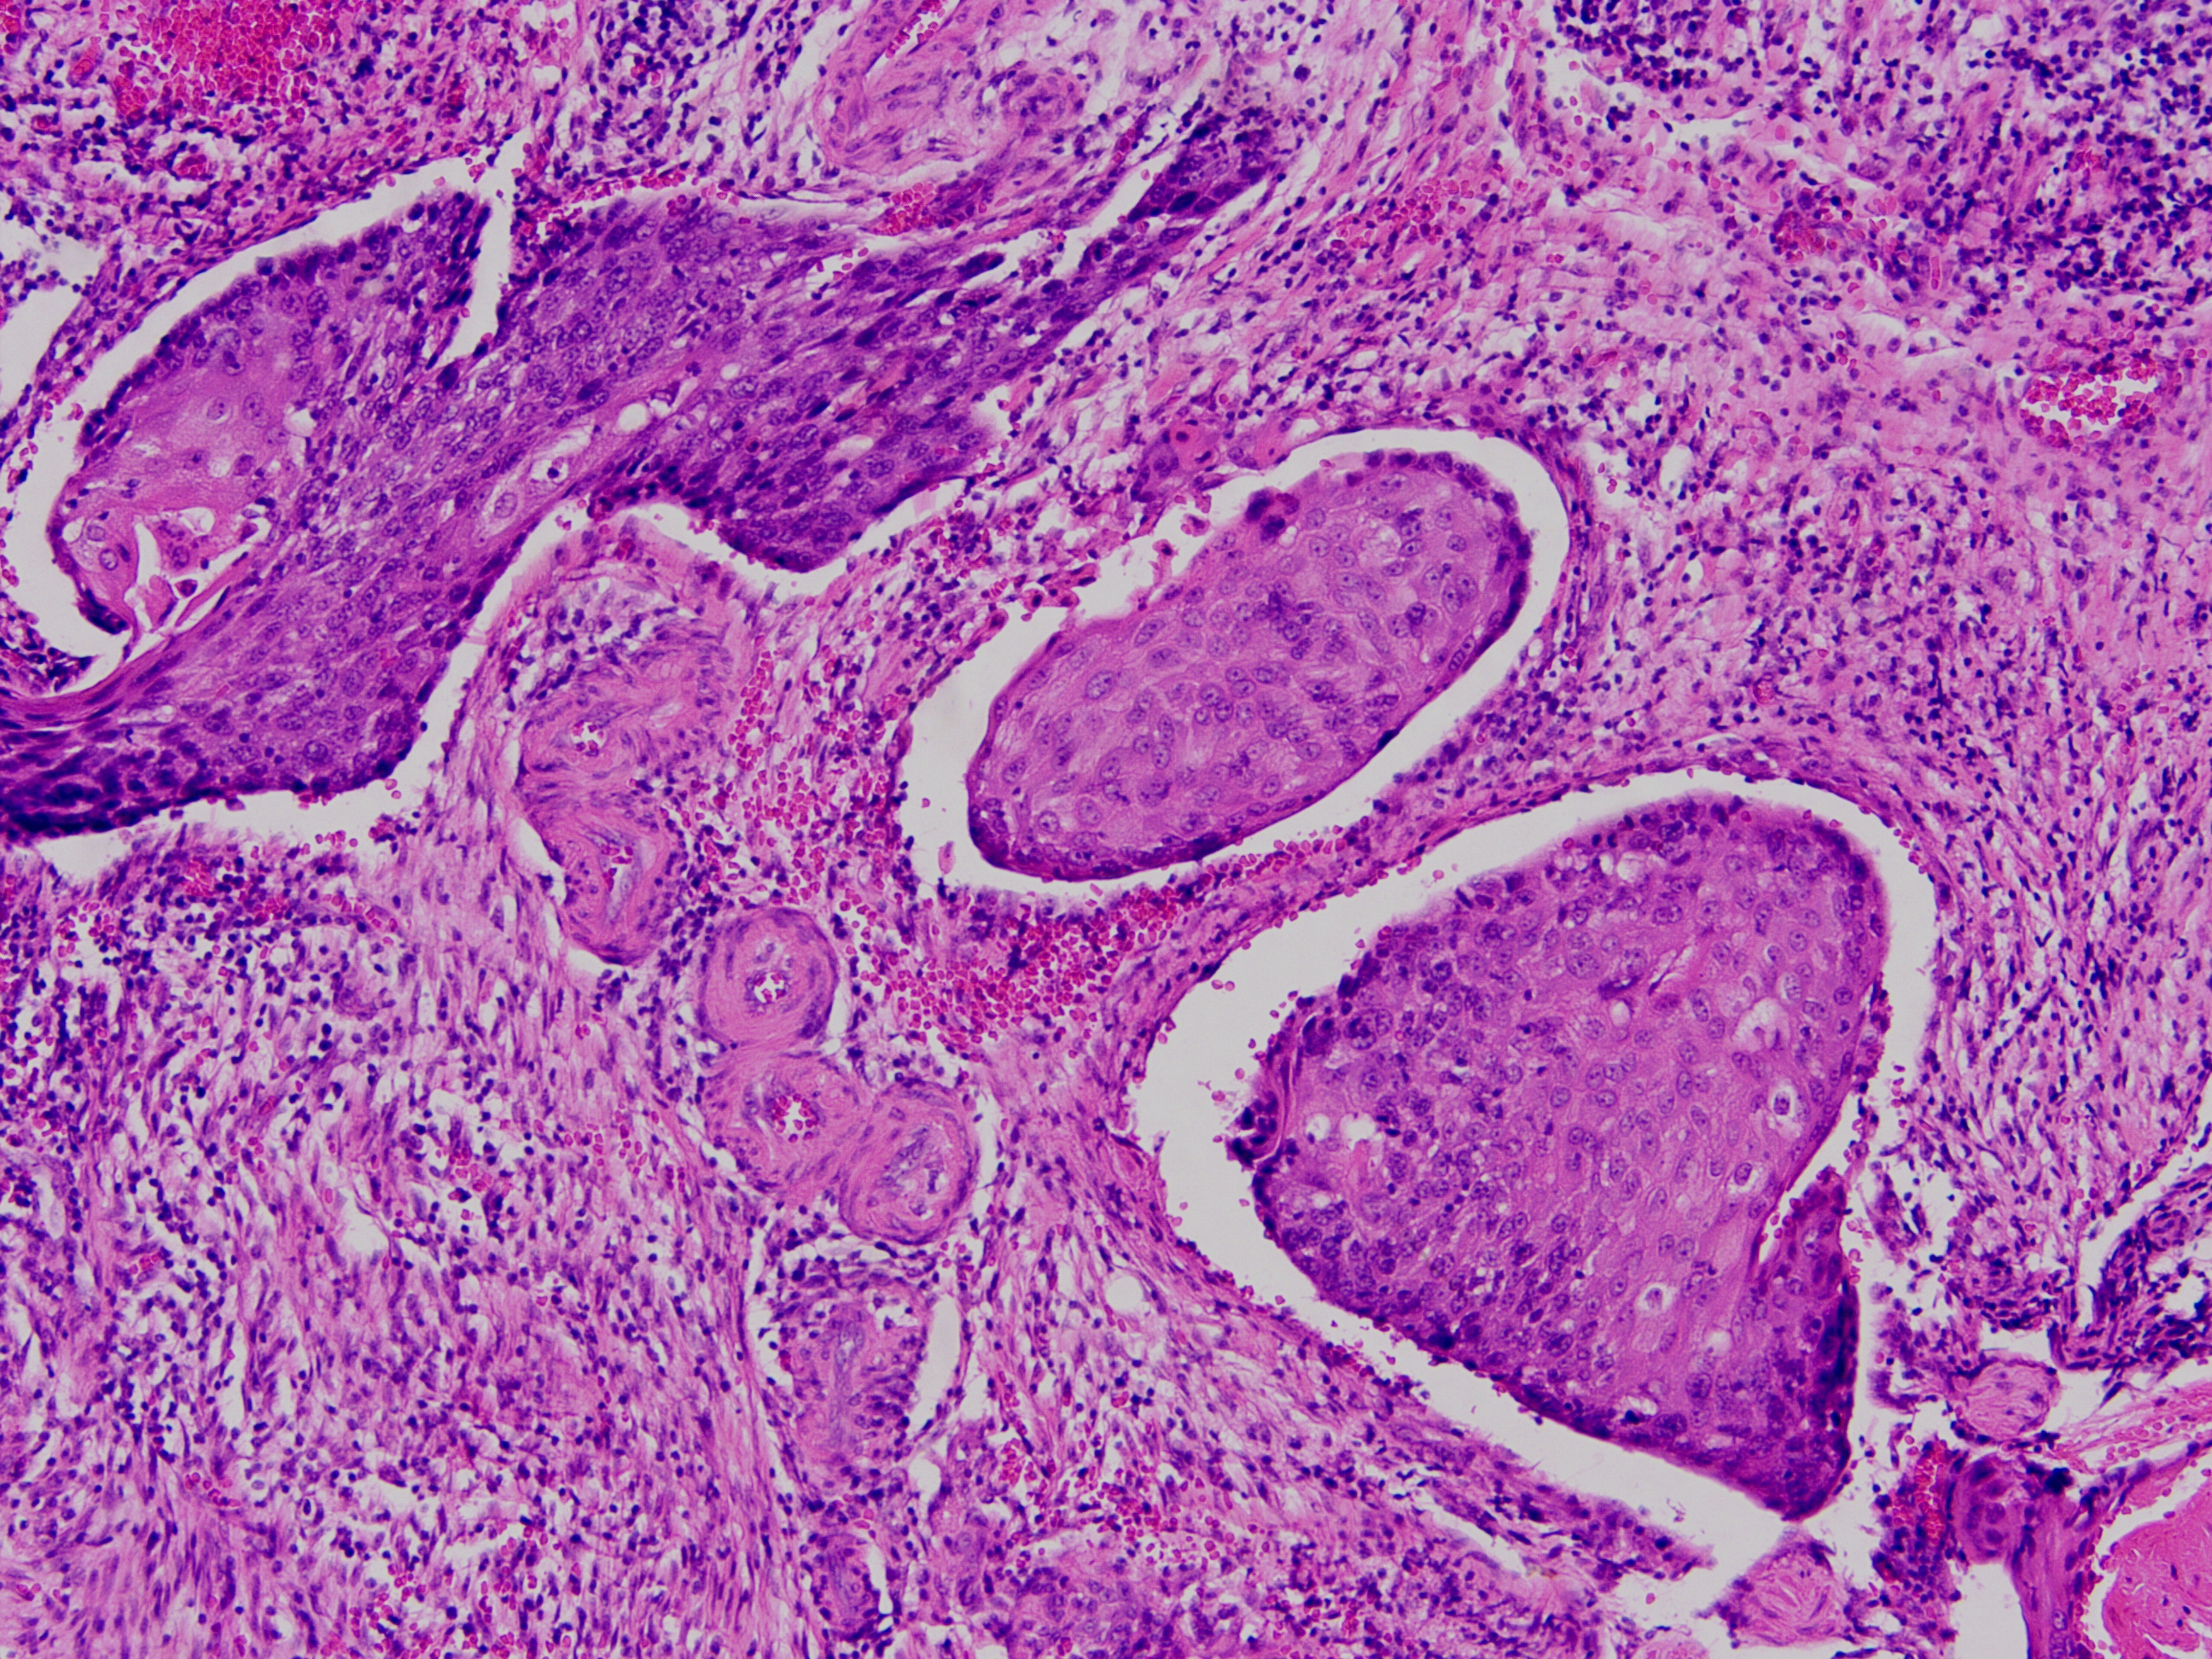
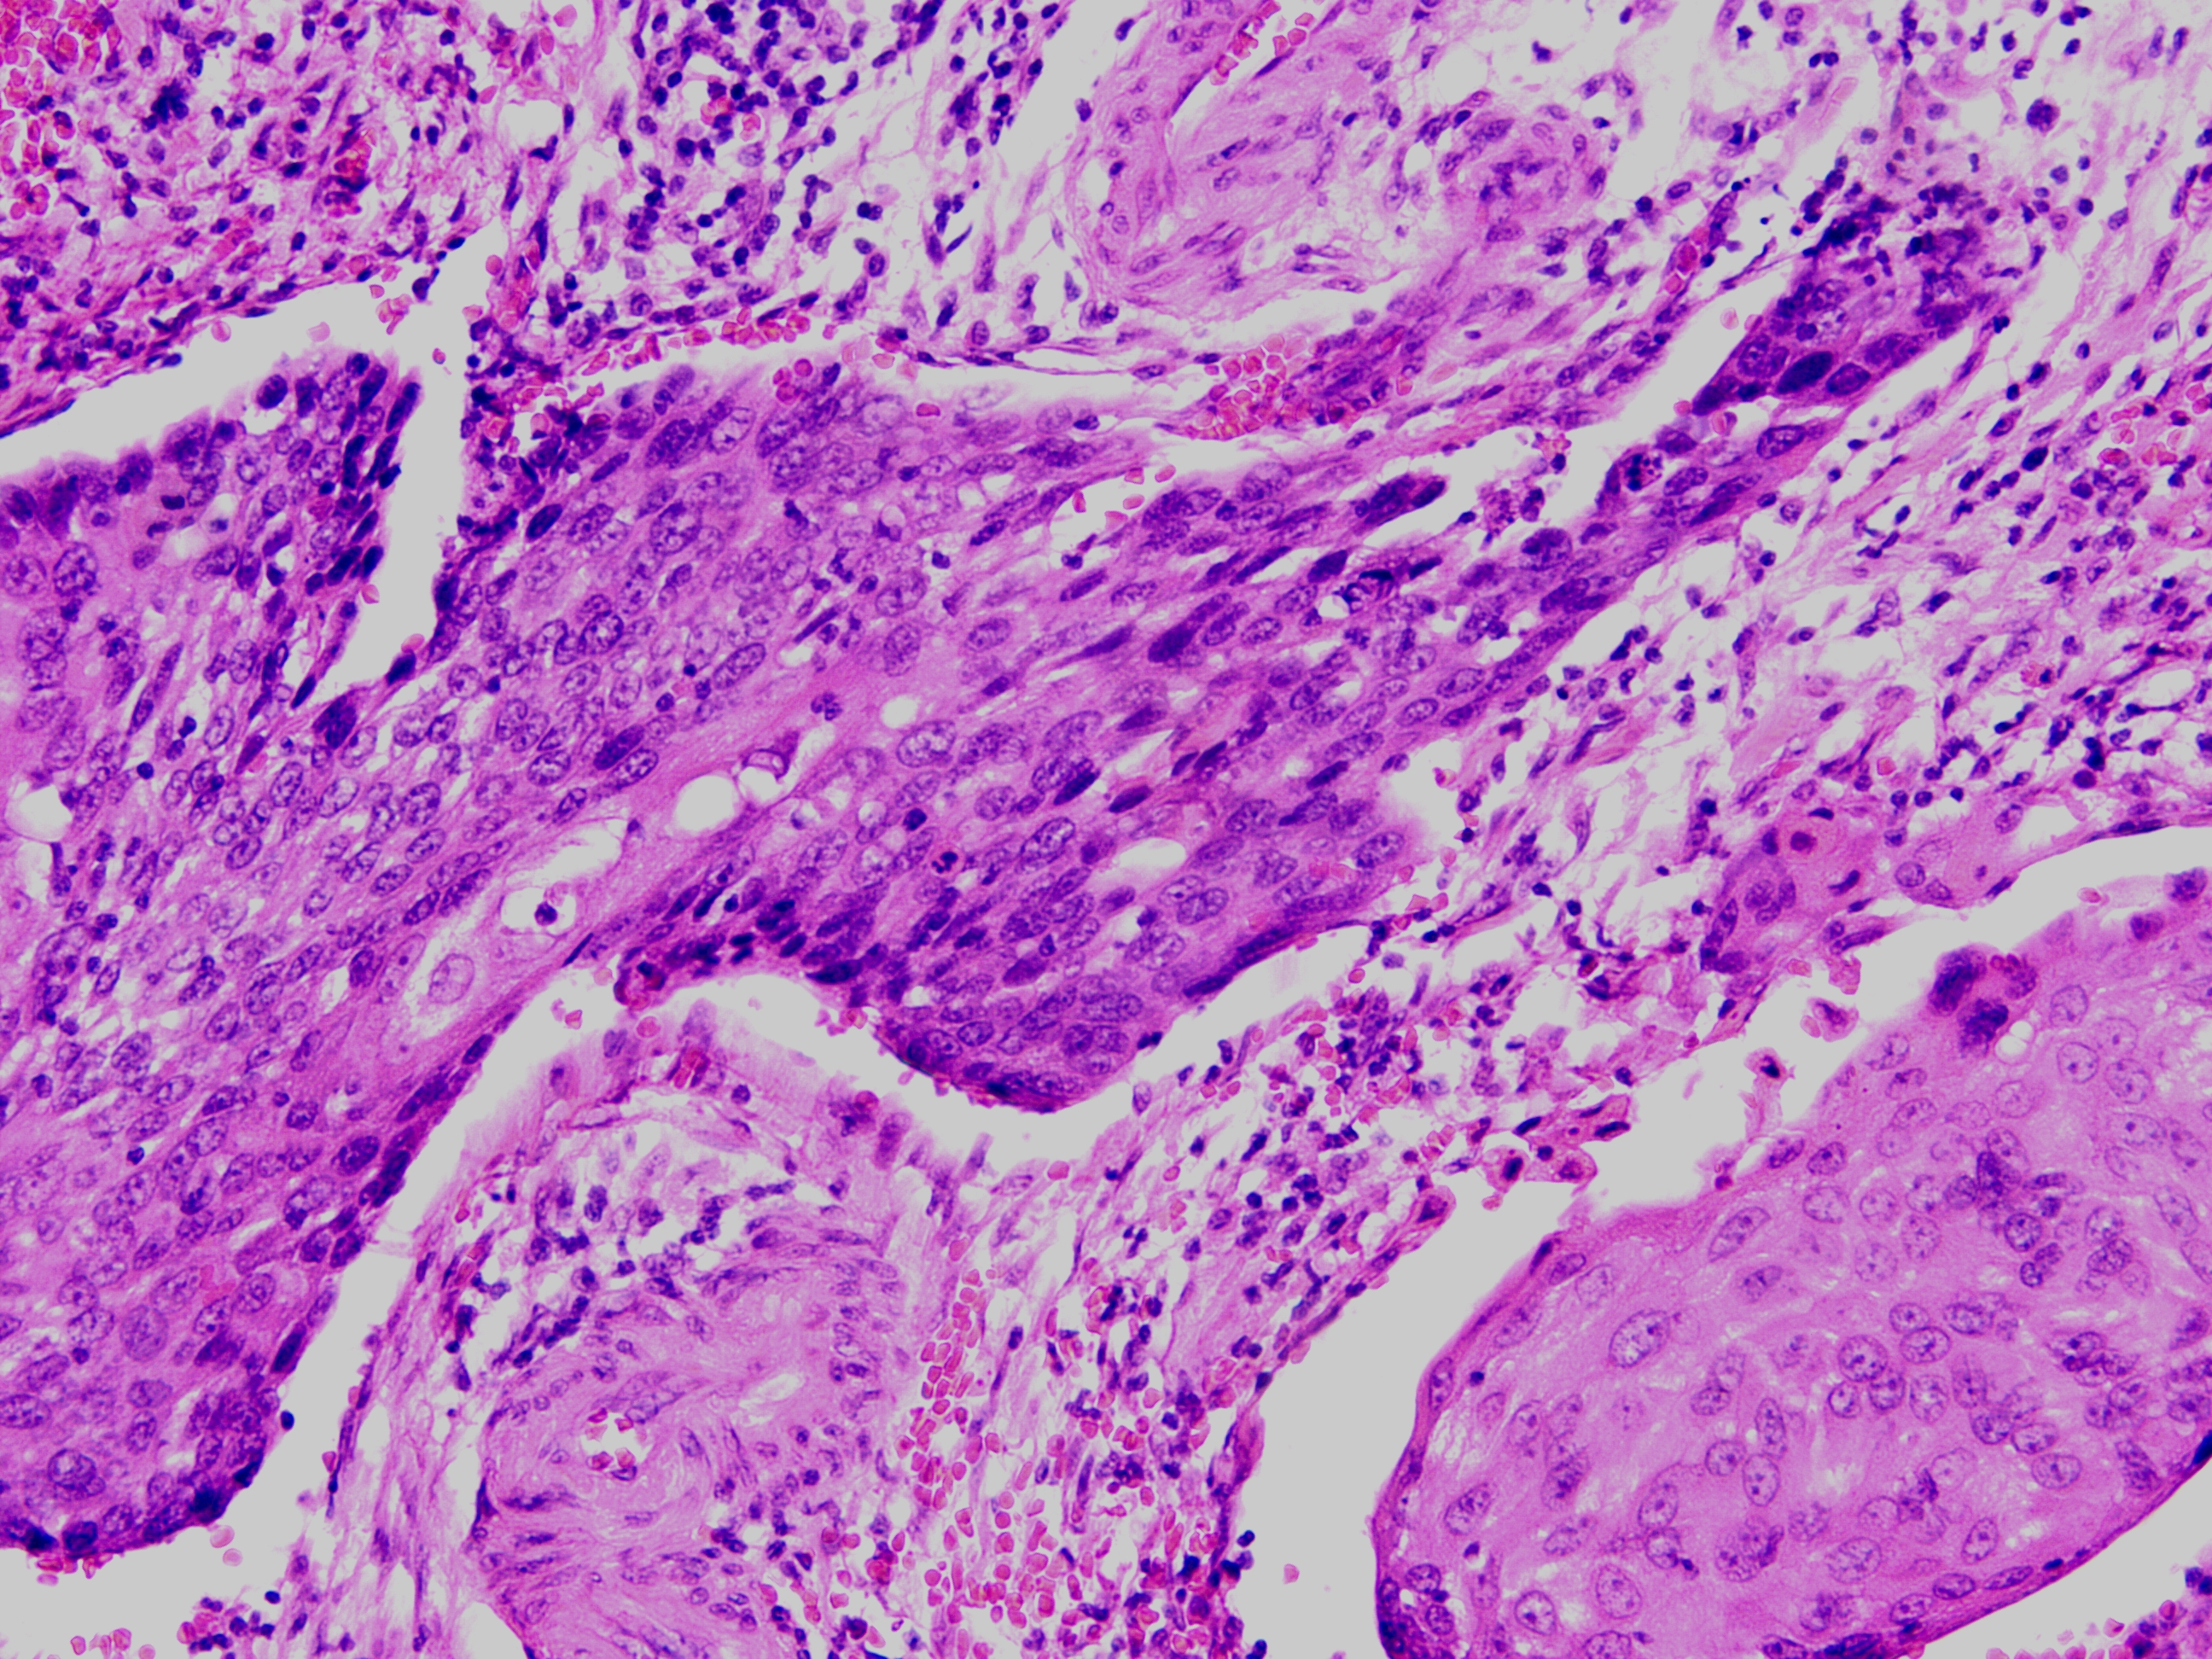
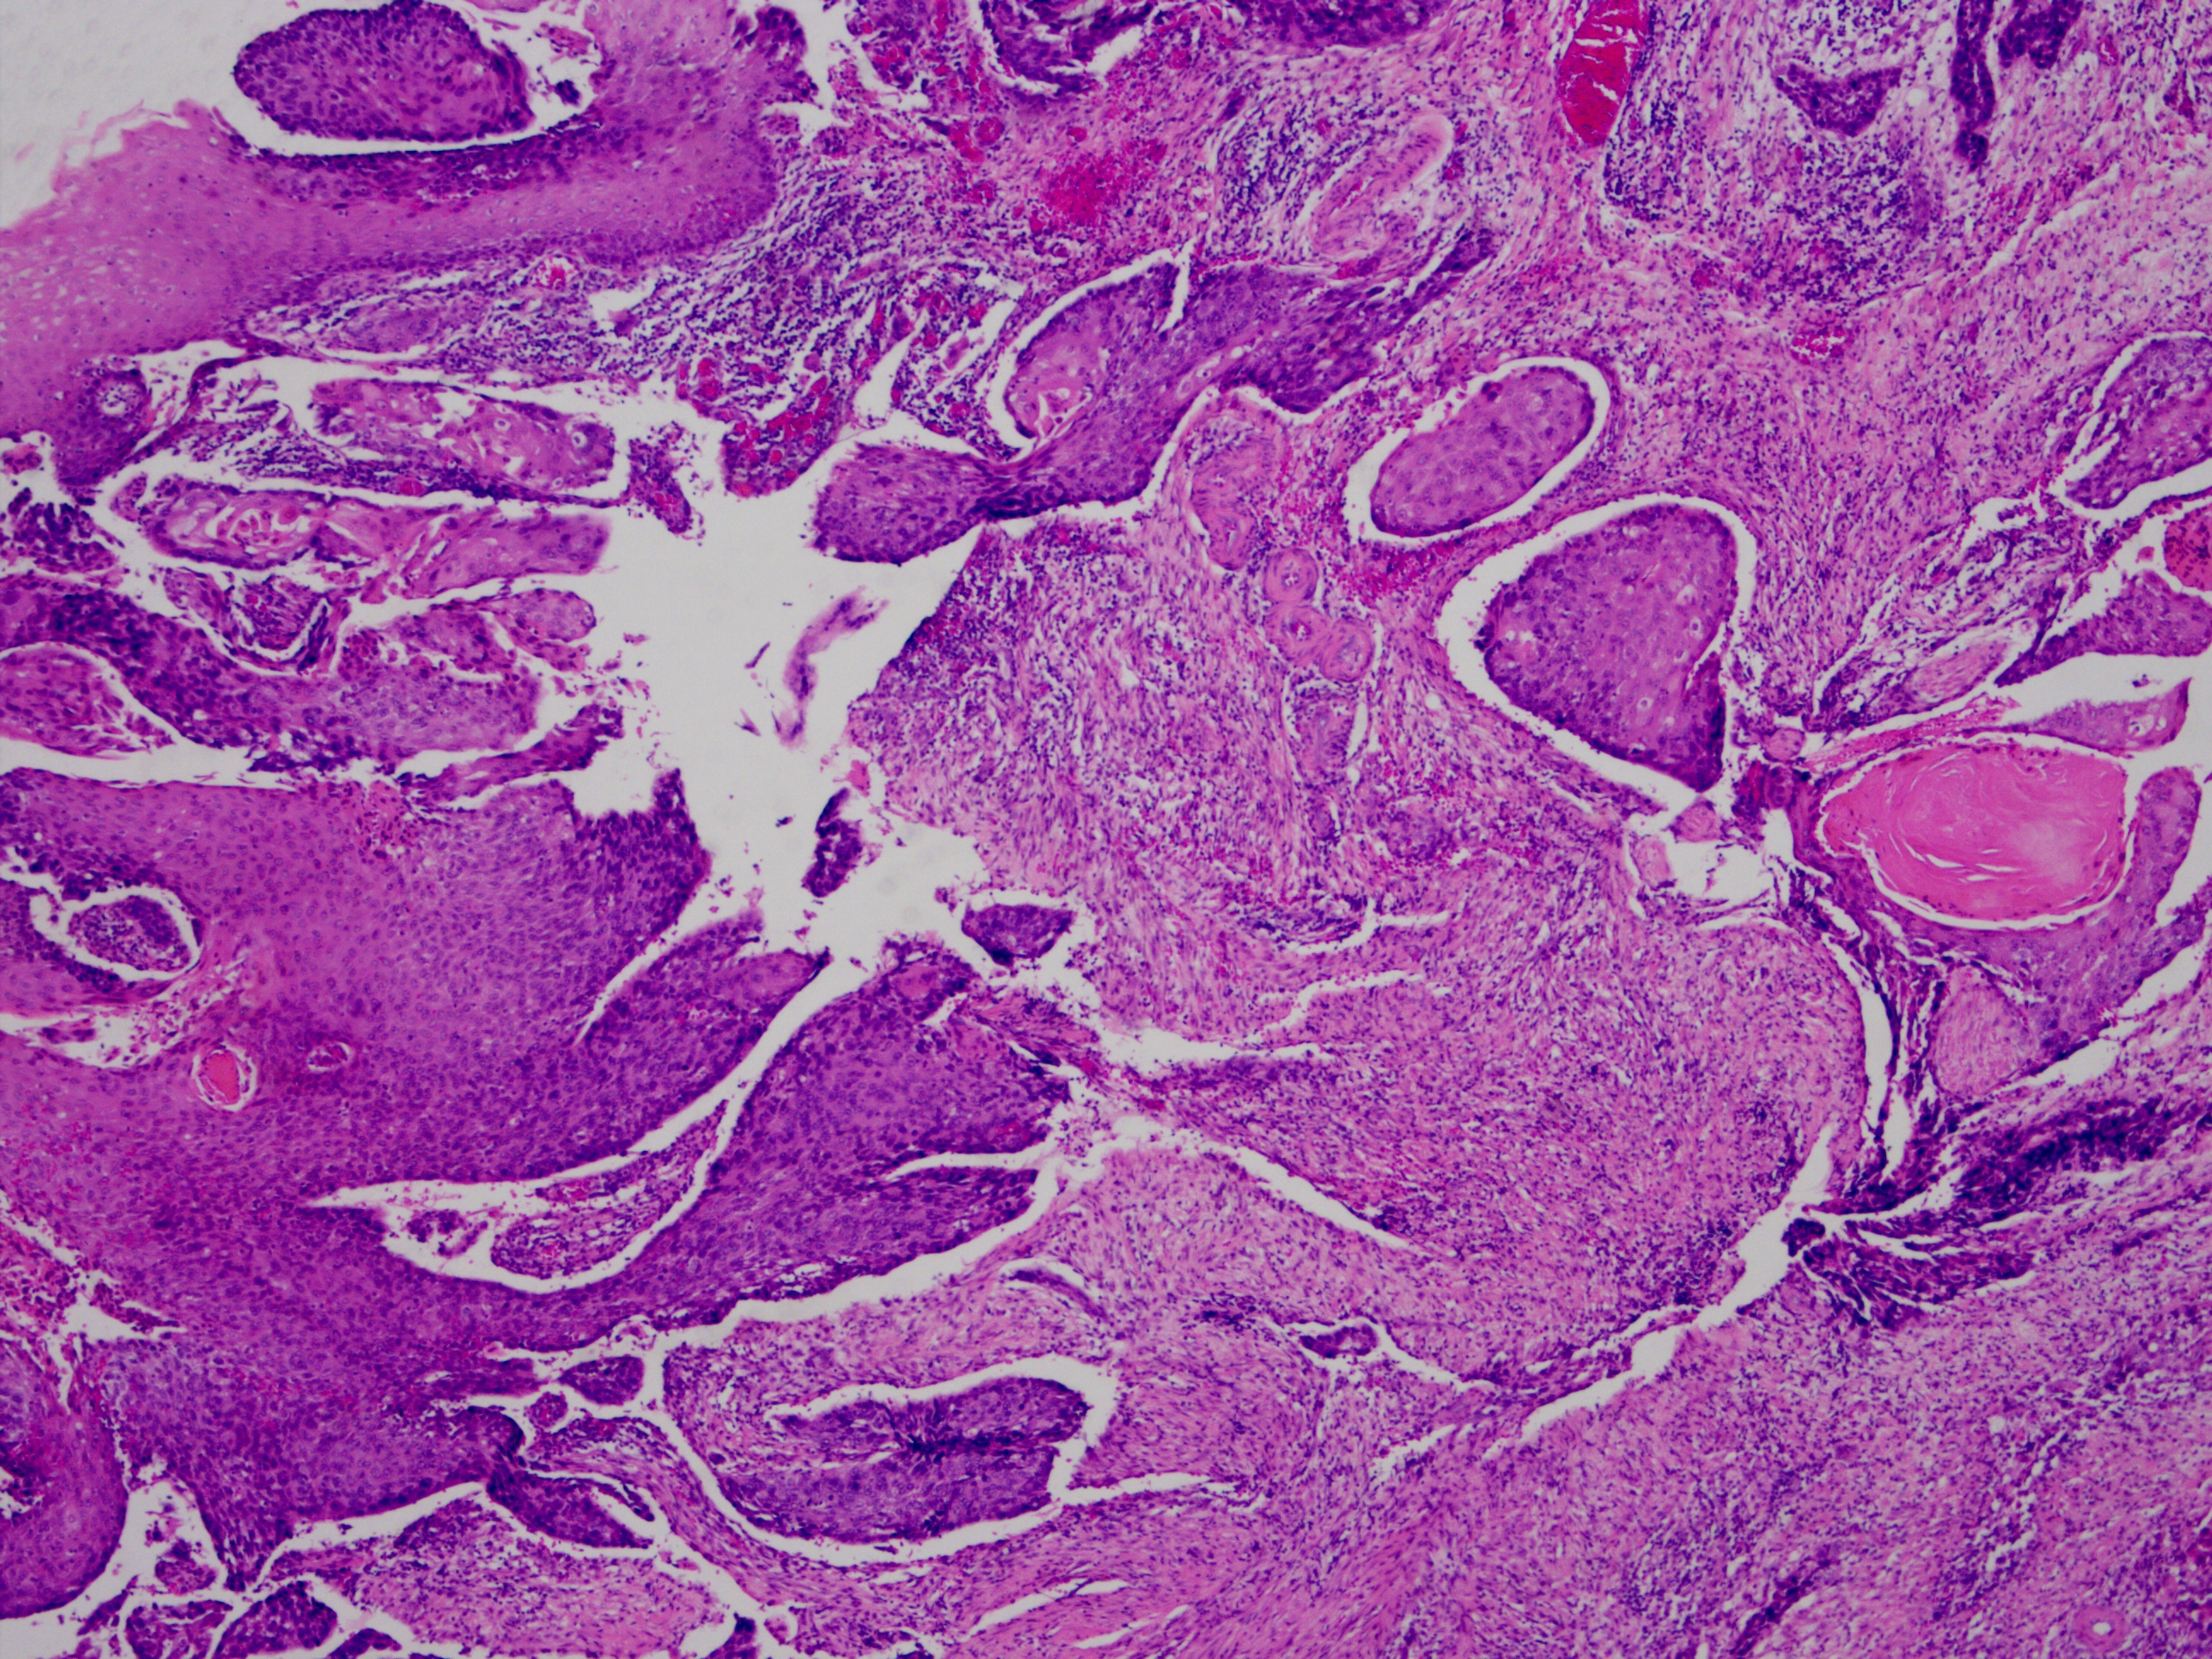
H&E-stained tissue from a patient who had surgery for a lesion of the tongue. The photos show the tumor core using 10x, 20x and 4x objectives, in that order.
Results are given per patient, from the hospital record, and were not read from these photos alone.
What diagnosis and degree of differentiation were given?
Moderately differentiated squamous cell carcinoma (G2).
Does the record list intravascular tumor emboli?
No.
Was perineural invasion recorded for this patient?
Yes, this was recorded.
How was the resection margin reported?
Negative.